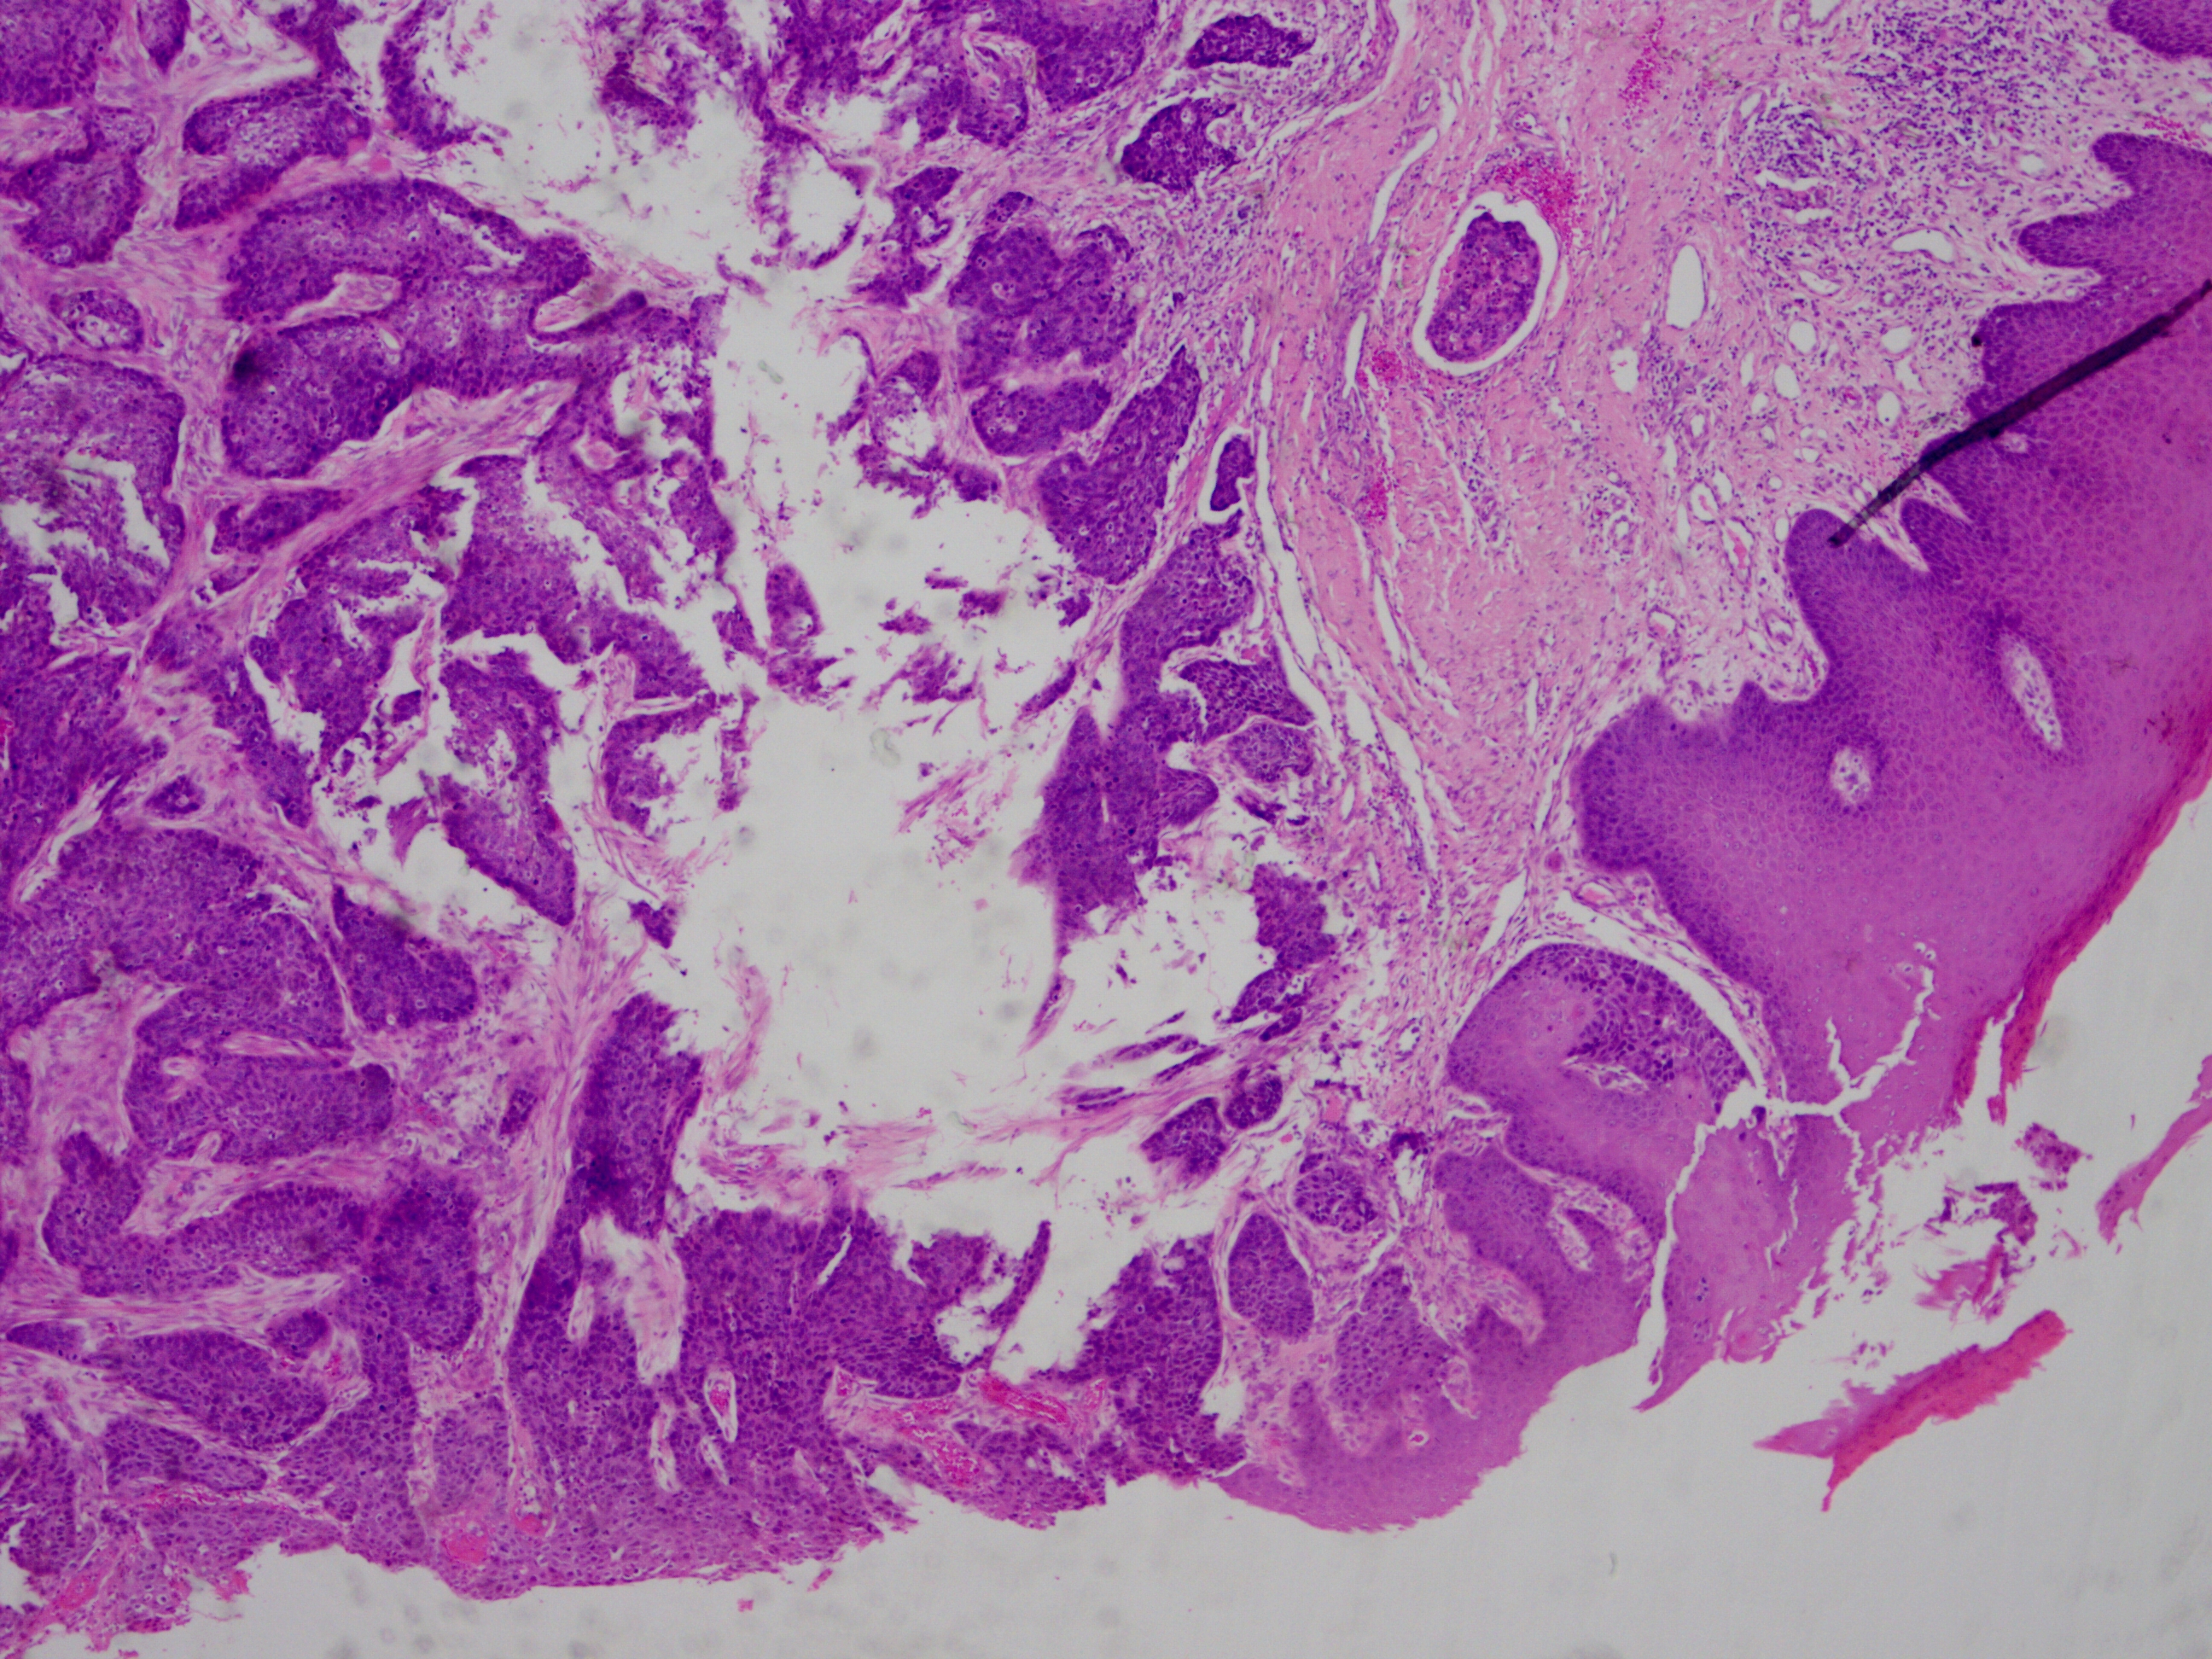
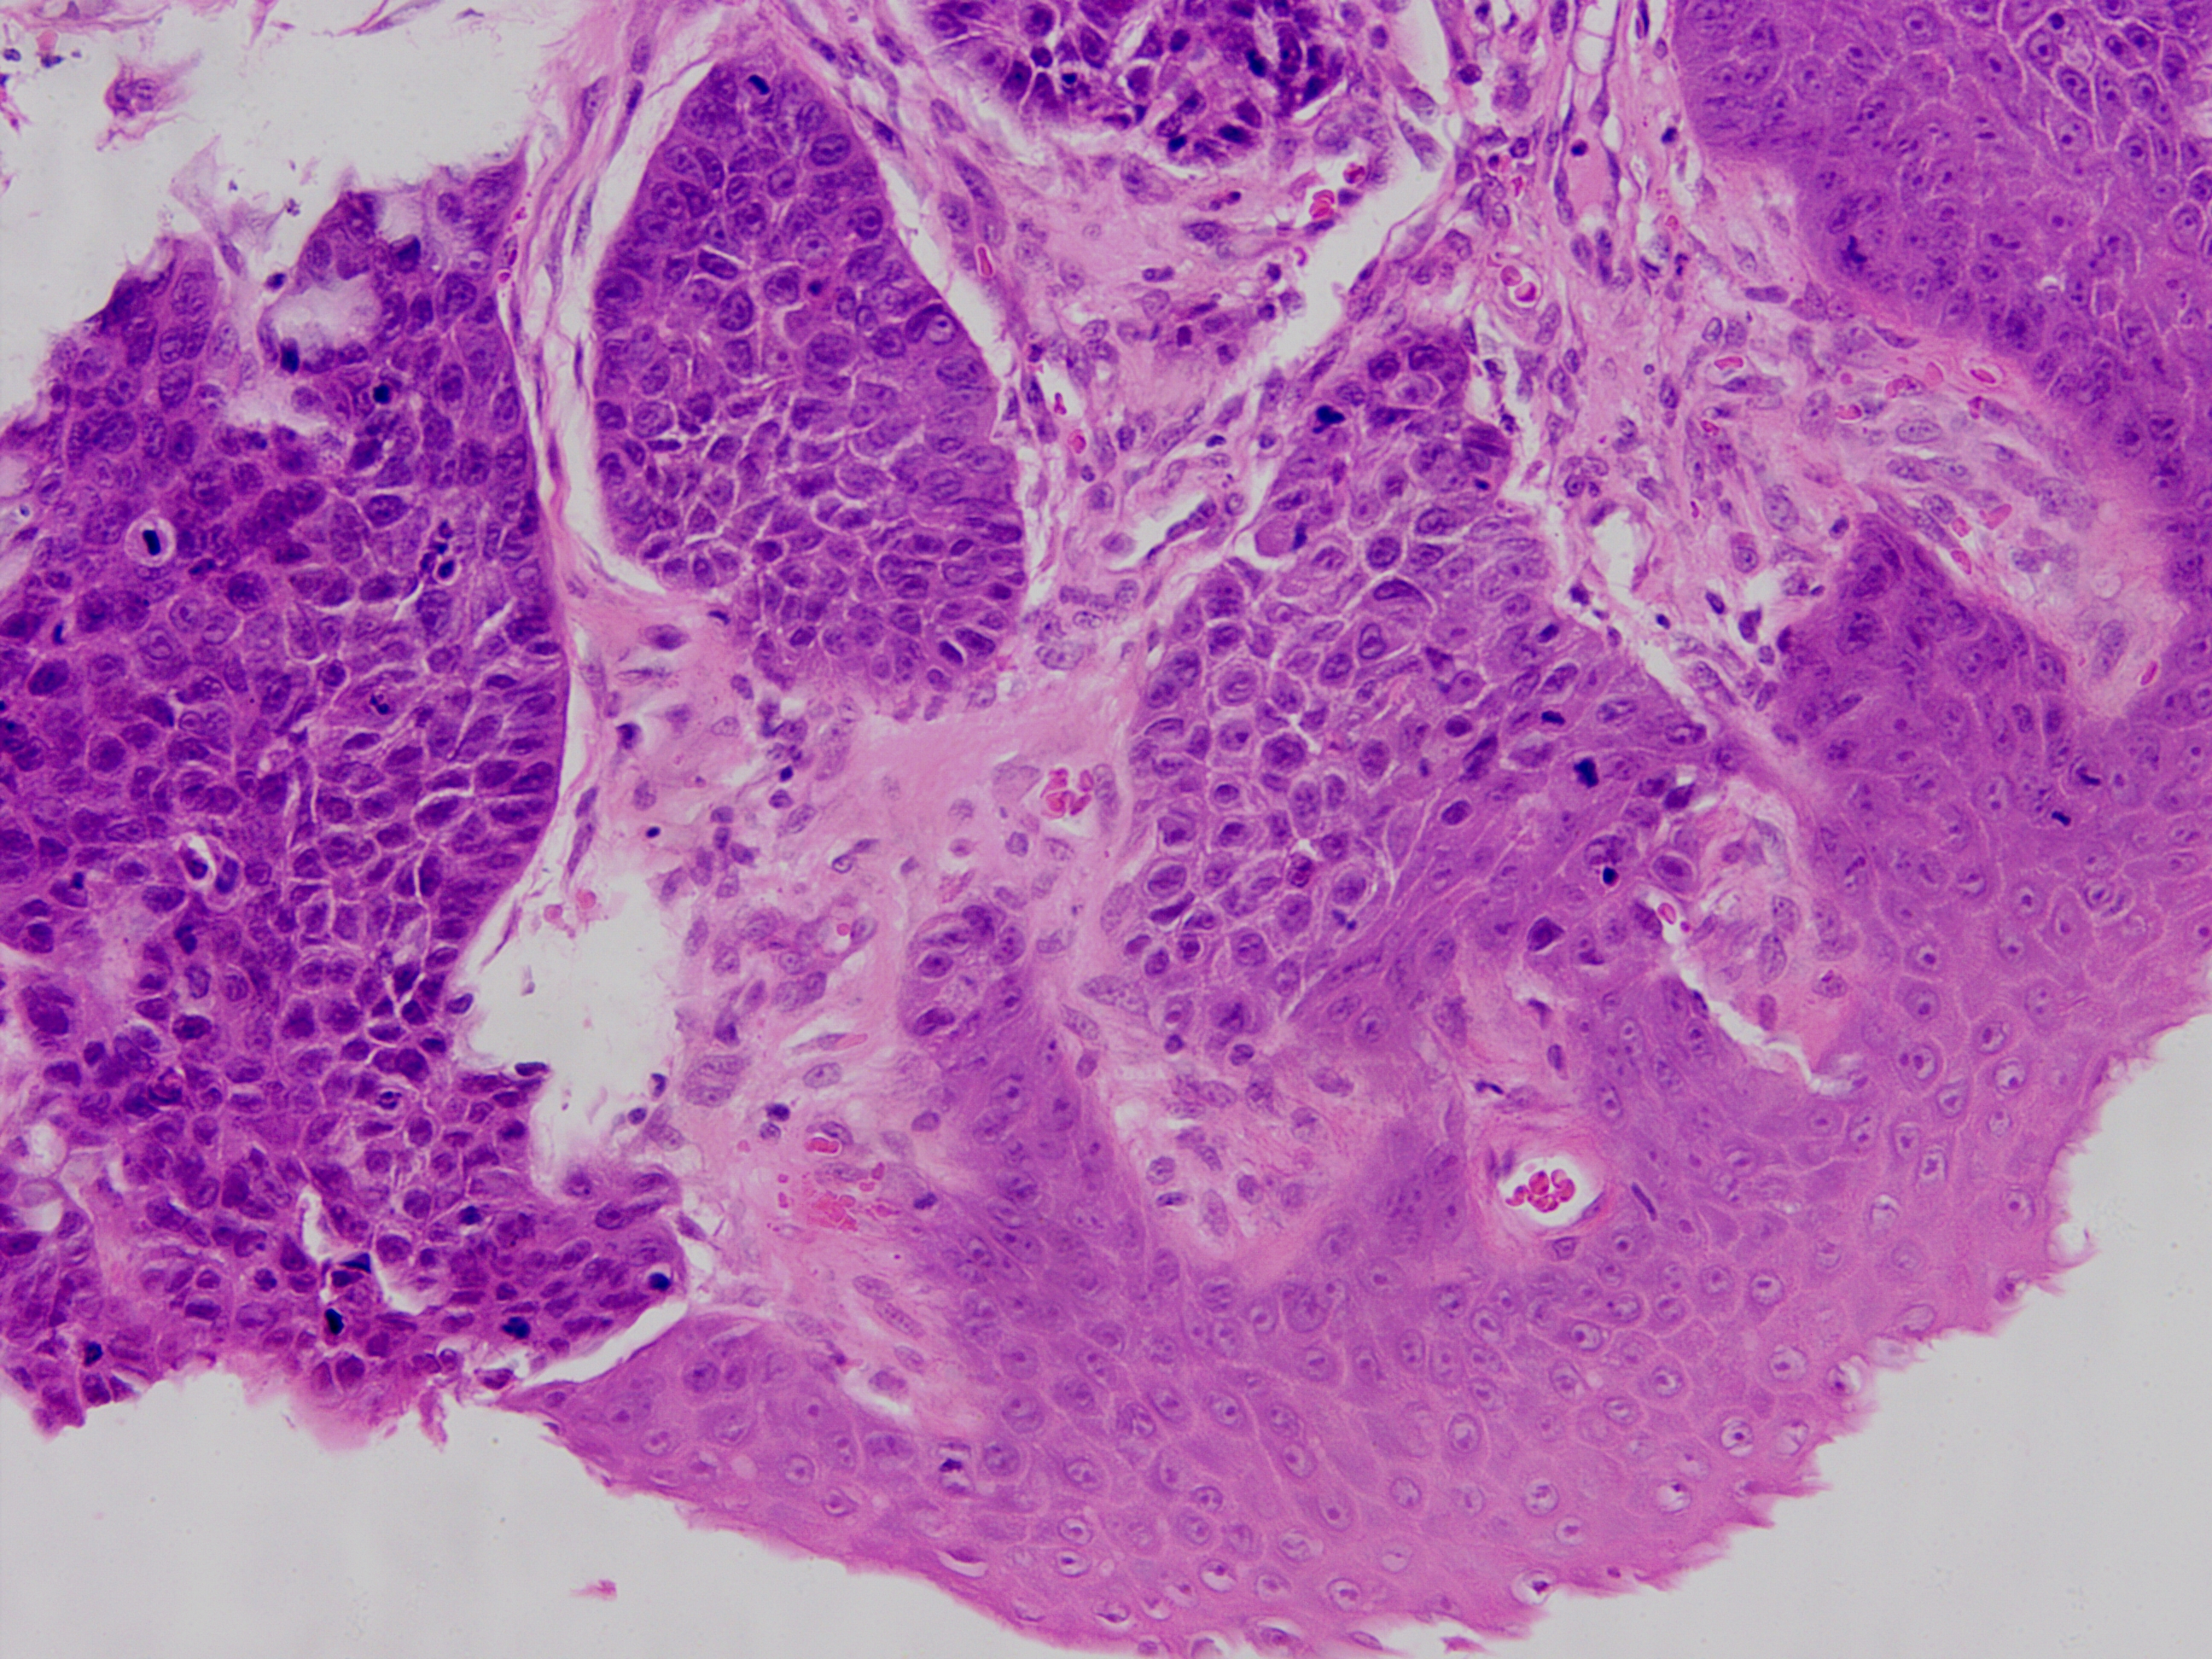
Hematoxylin and eosin section from the gingiva or jaw, with the lesion photographed through the microscope.
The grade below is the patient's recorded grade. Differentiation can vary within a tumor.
The diagnosis is poorly differentiated oral squamous cell carcinoma.